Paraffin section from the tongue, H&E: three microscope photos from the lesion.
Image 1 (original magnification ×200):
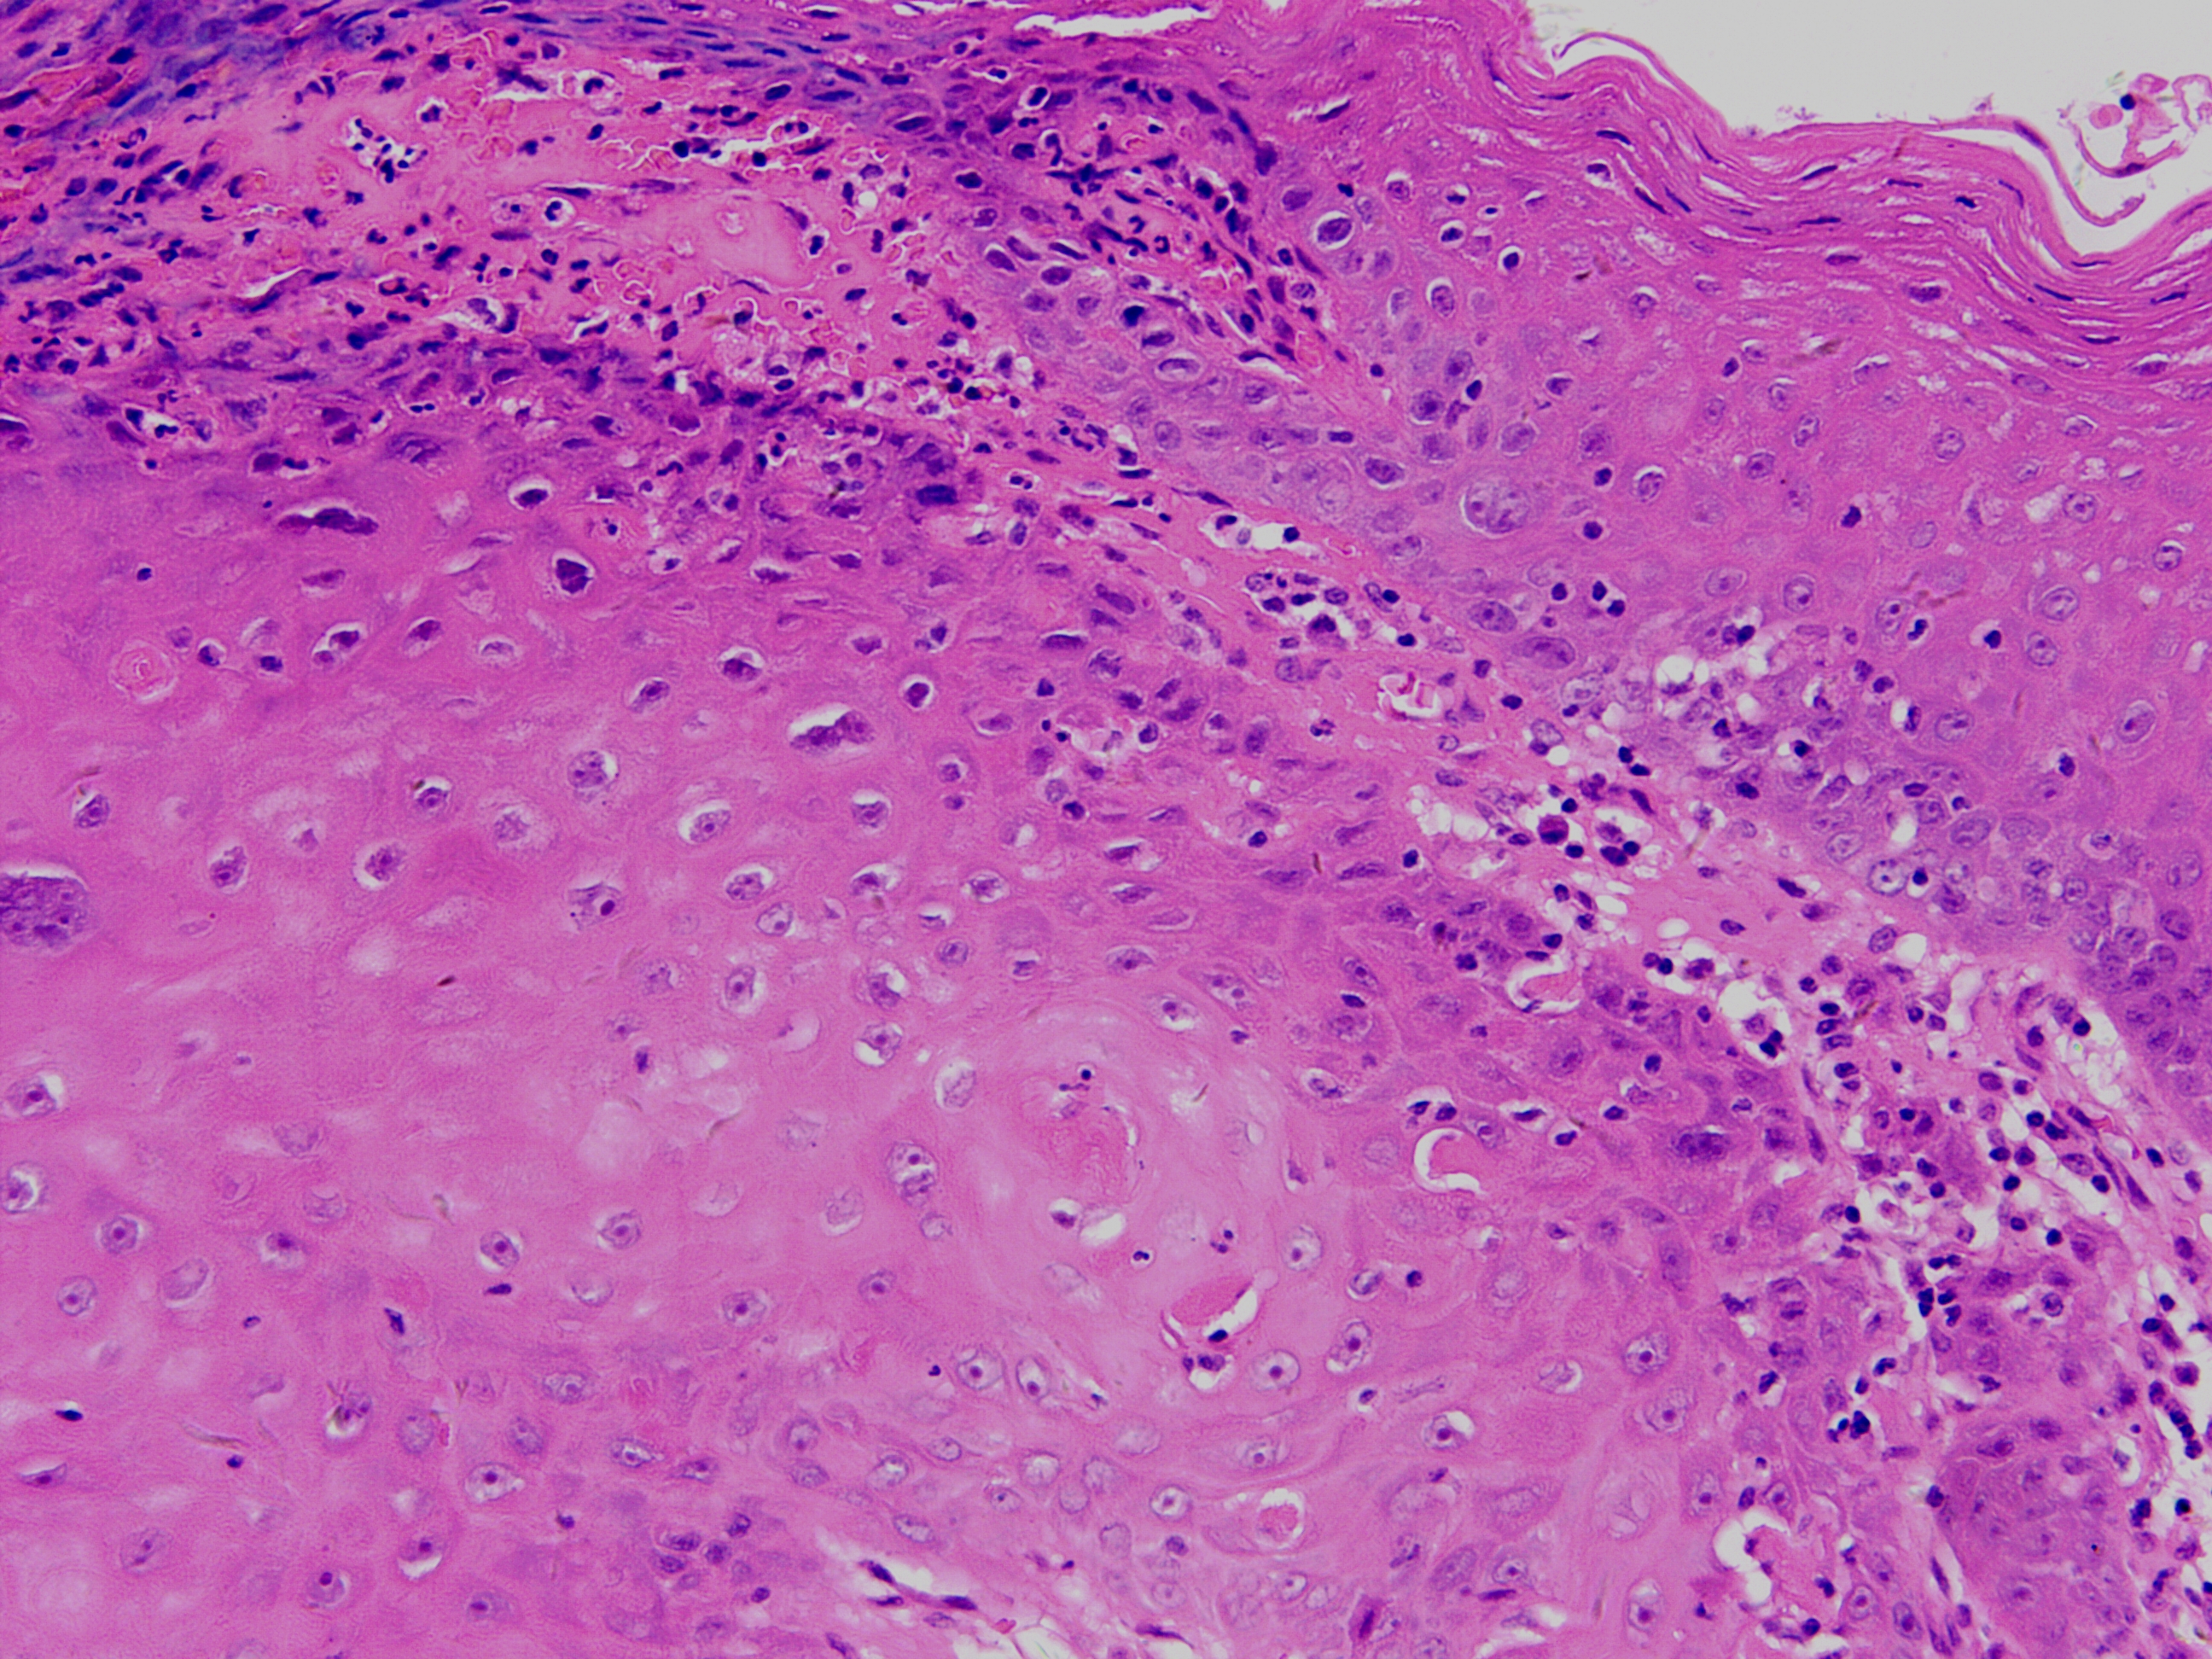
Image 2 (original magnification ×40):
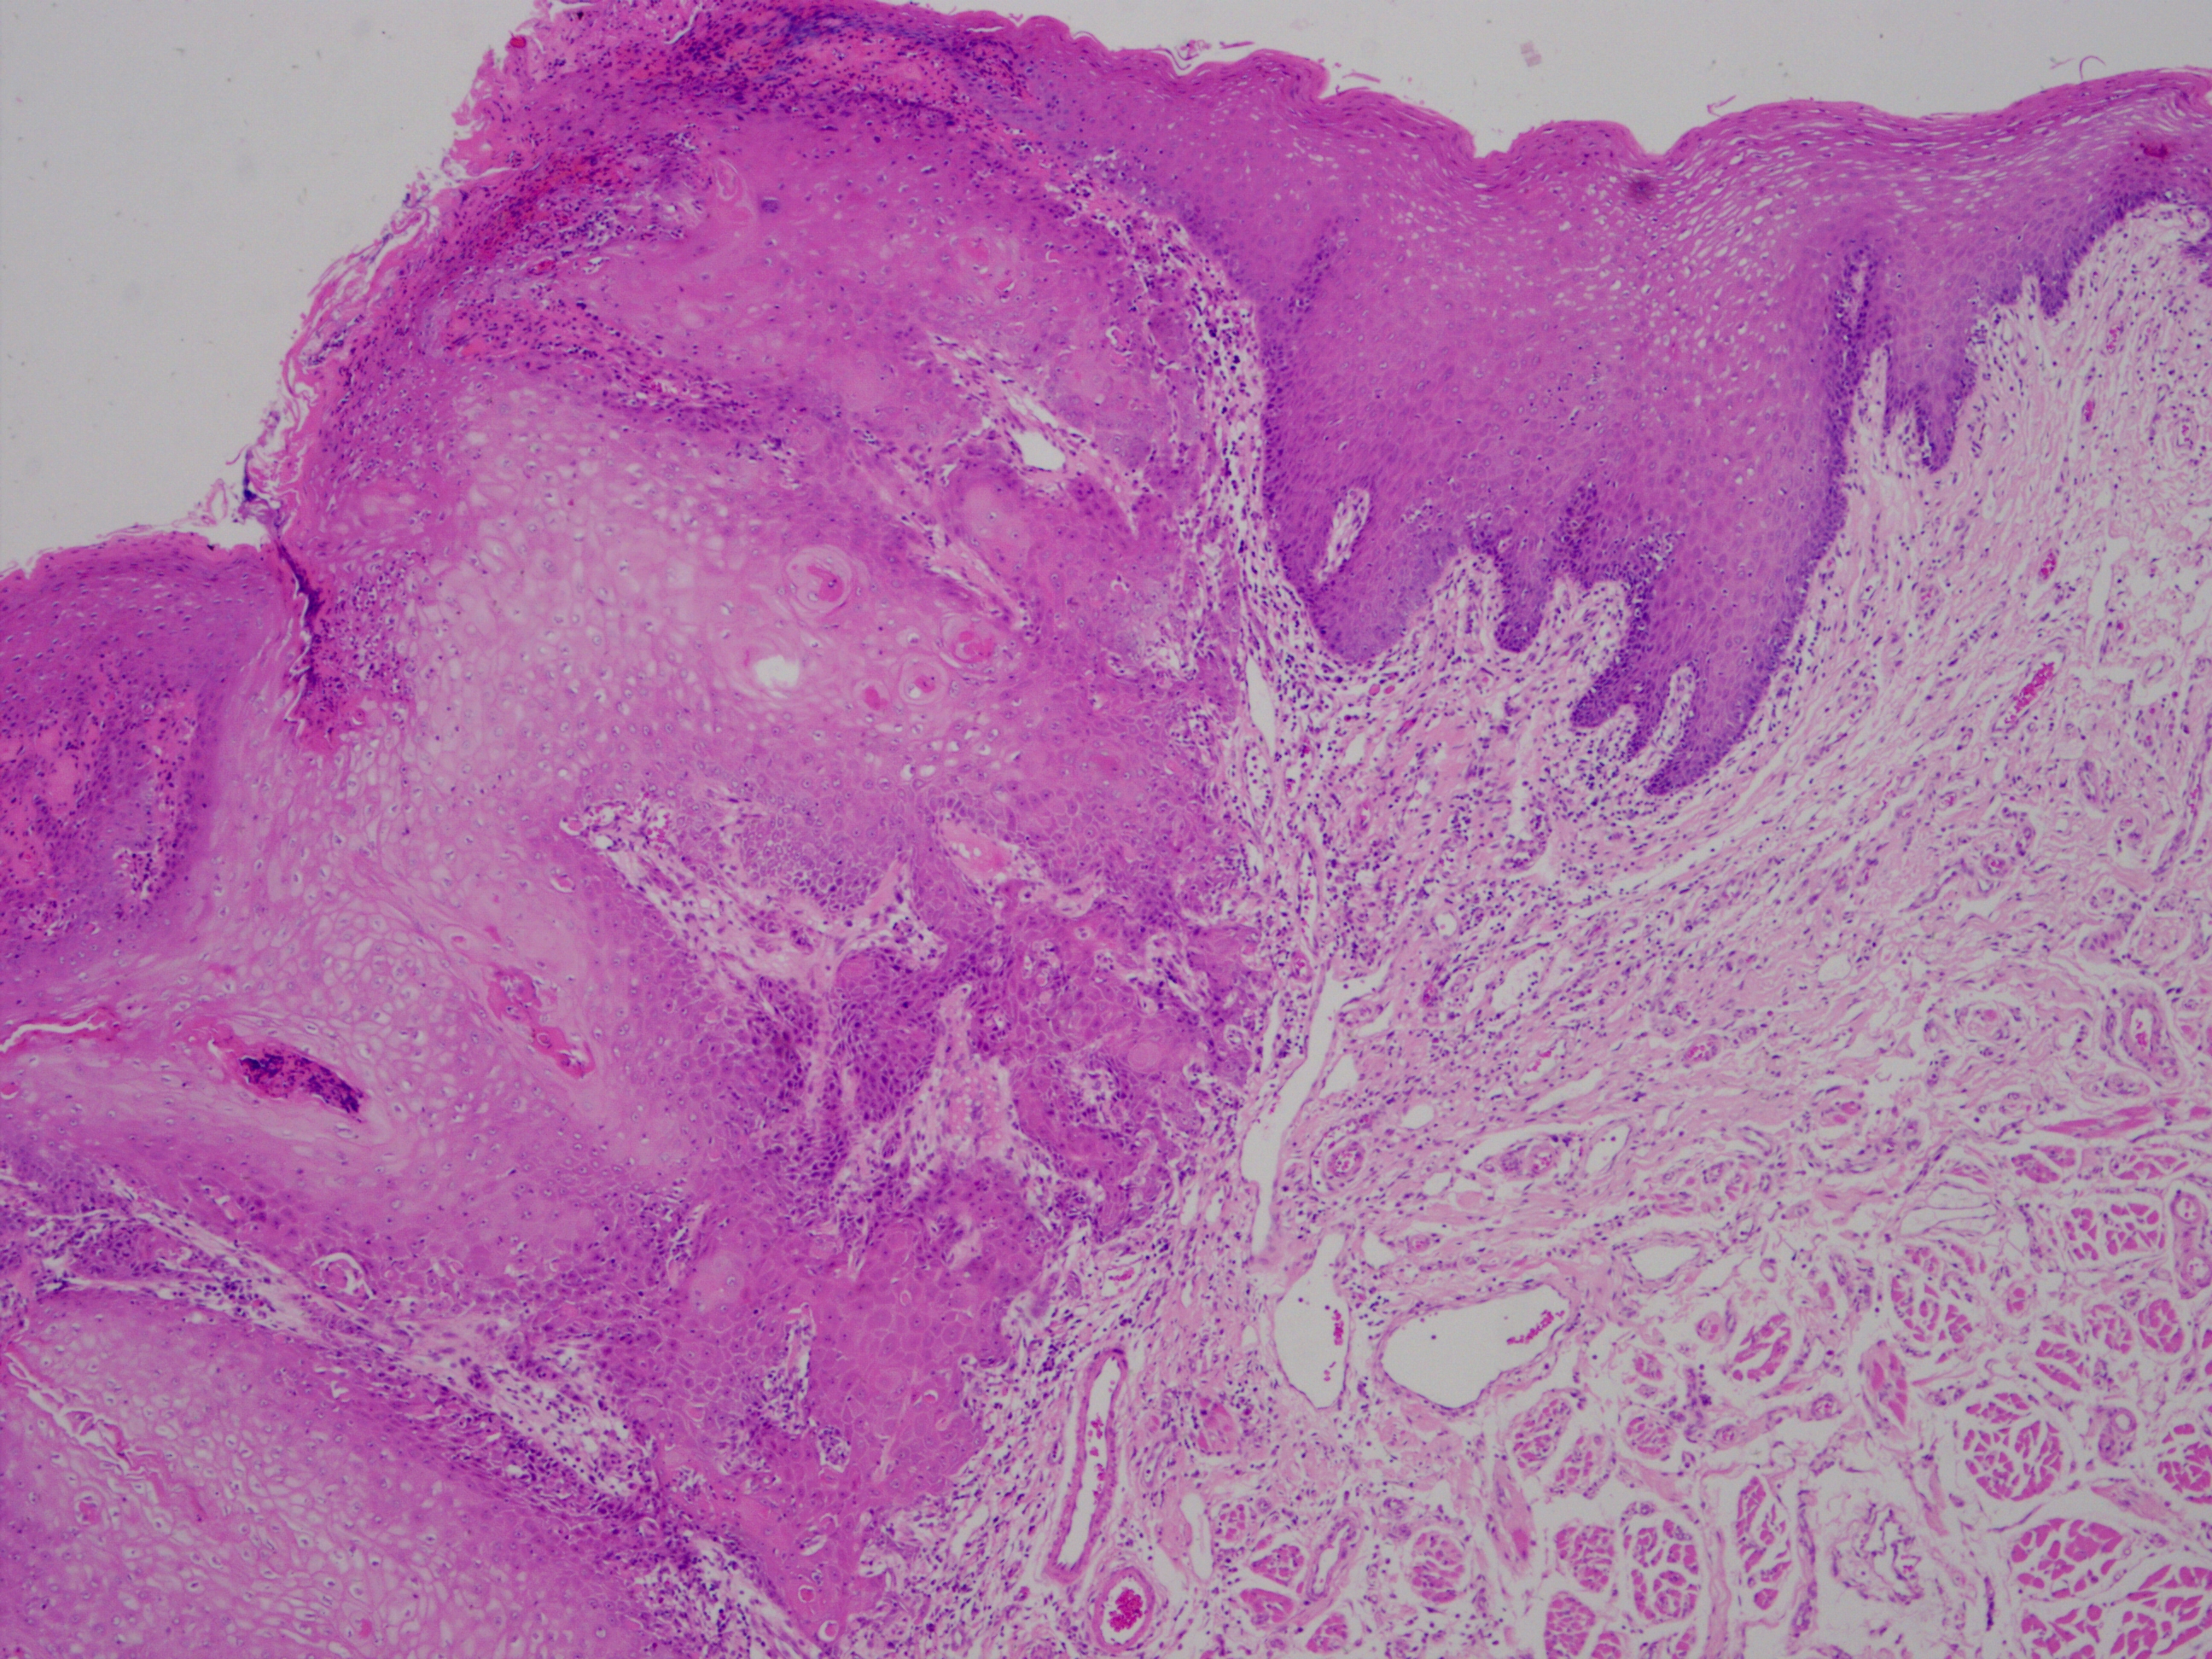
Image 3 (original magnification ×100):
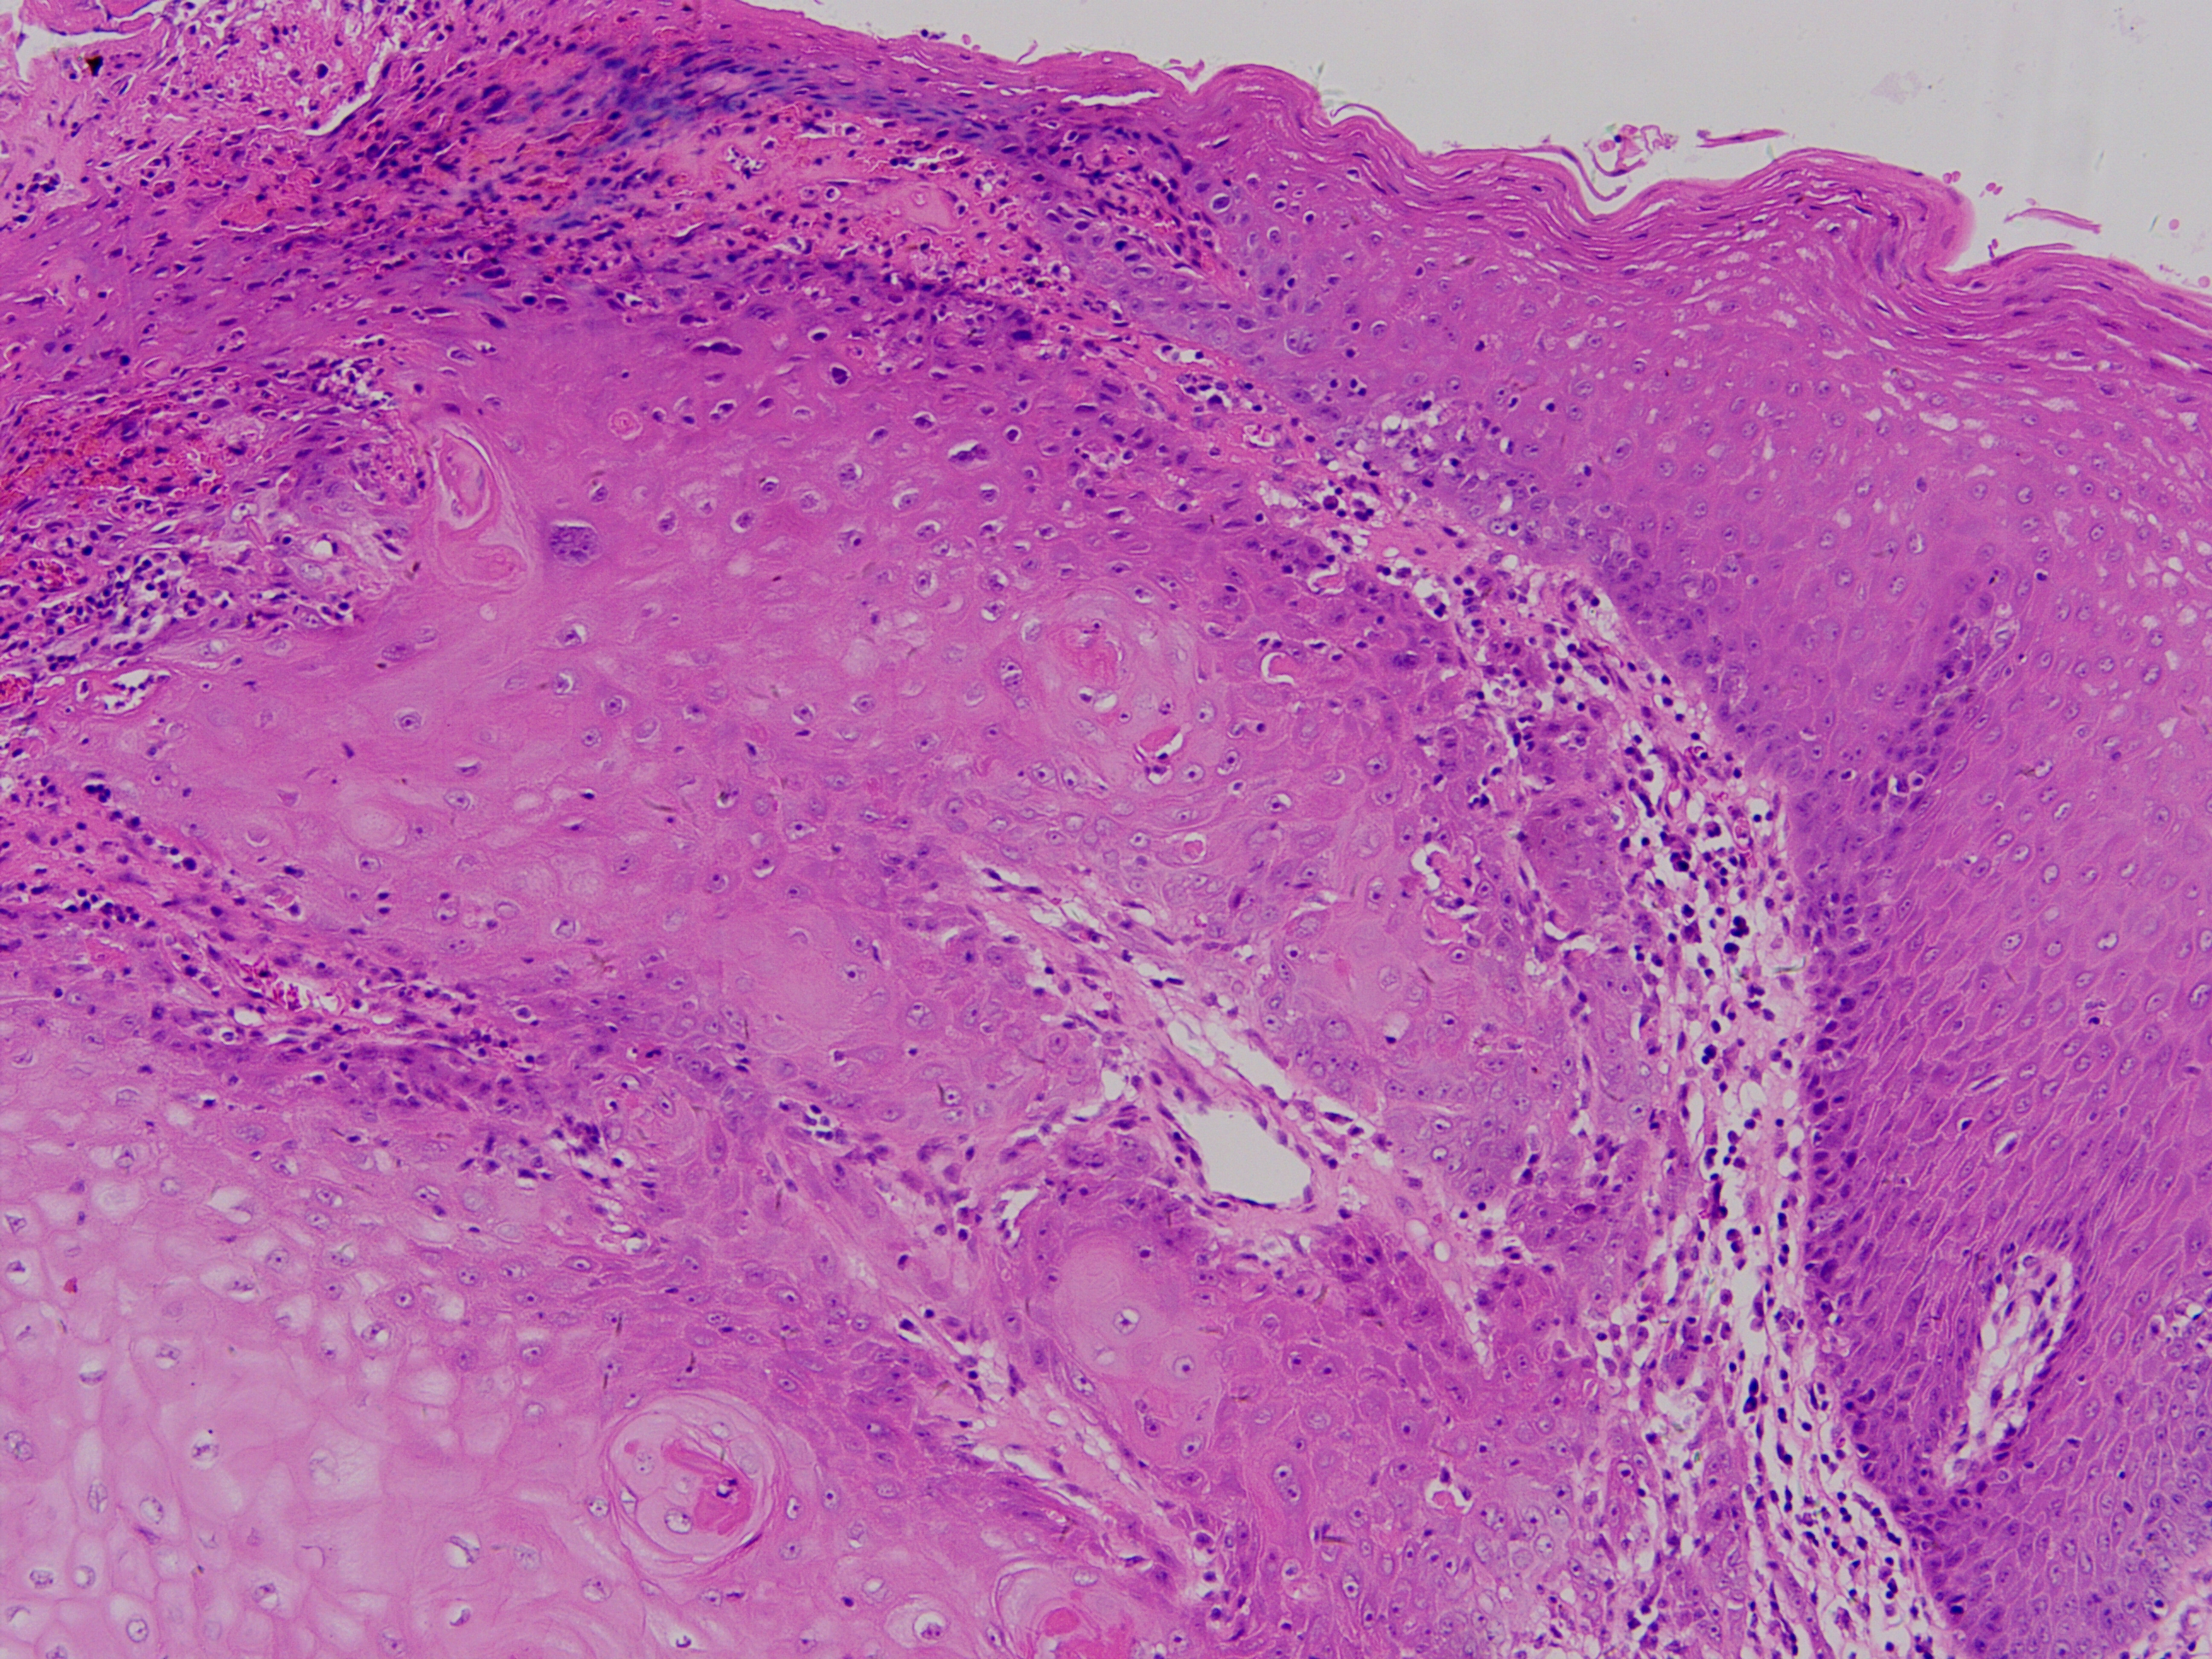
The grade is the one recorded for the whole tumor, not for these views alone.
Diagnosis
Squamous cell carcinoma, well differentiated.